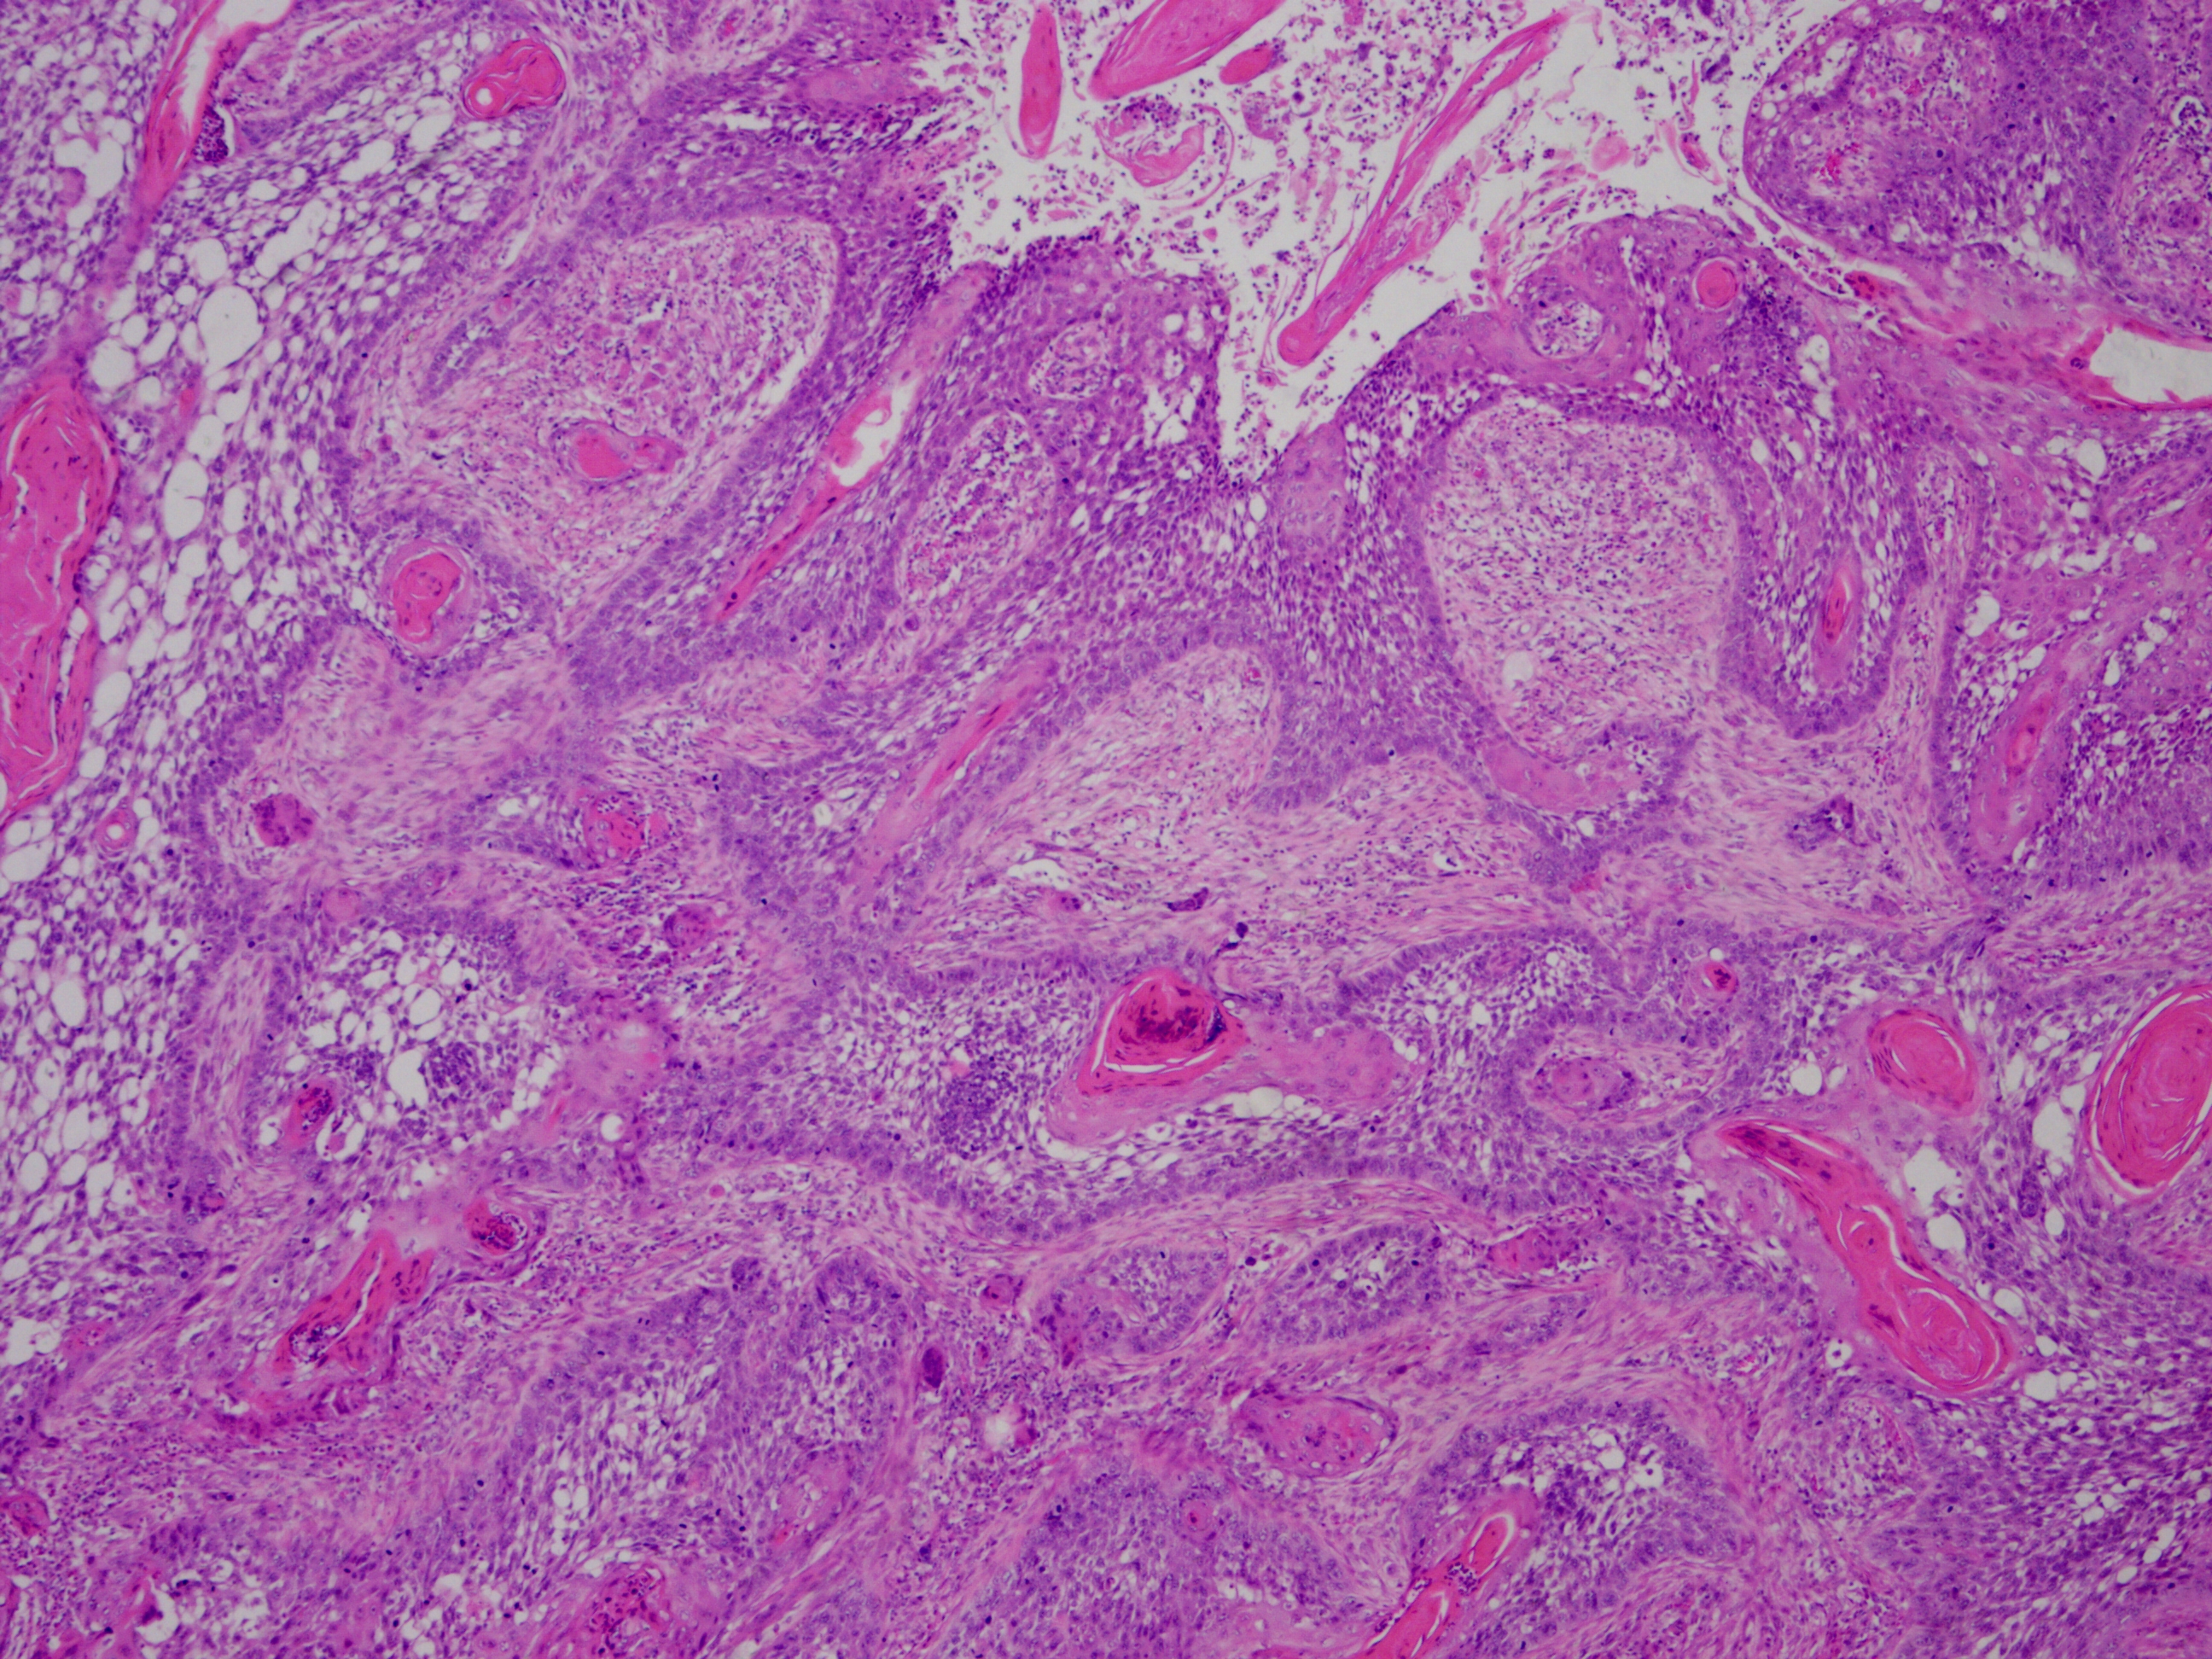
View 1: original magnification x40.
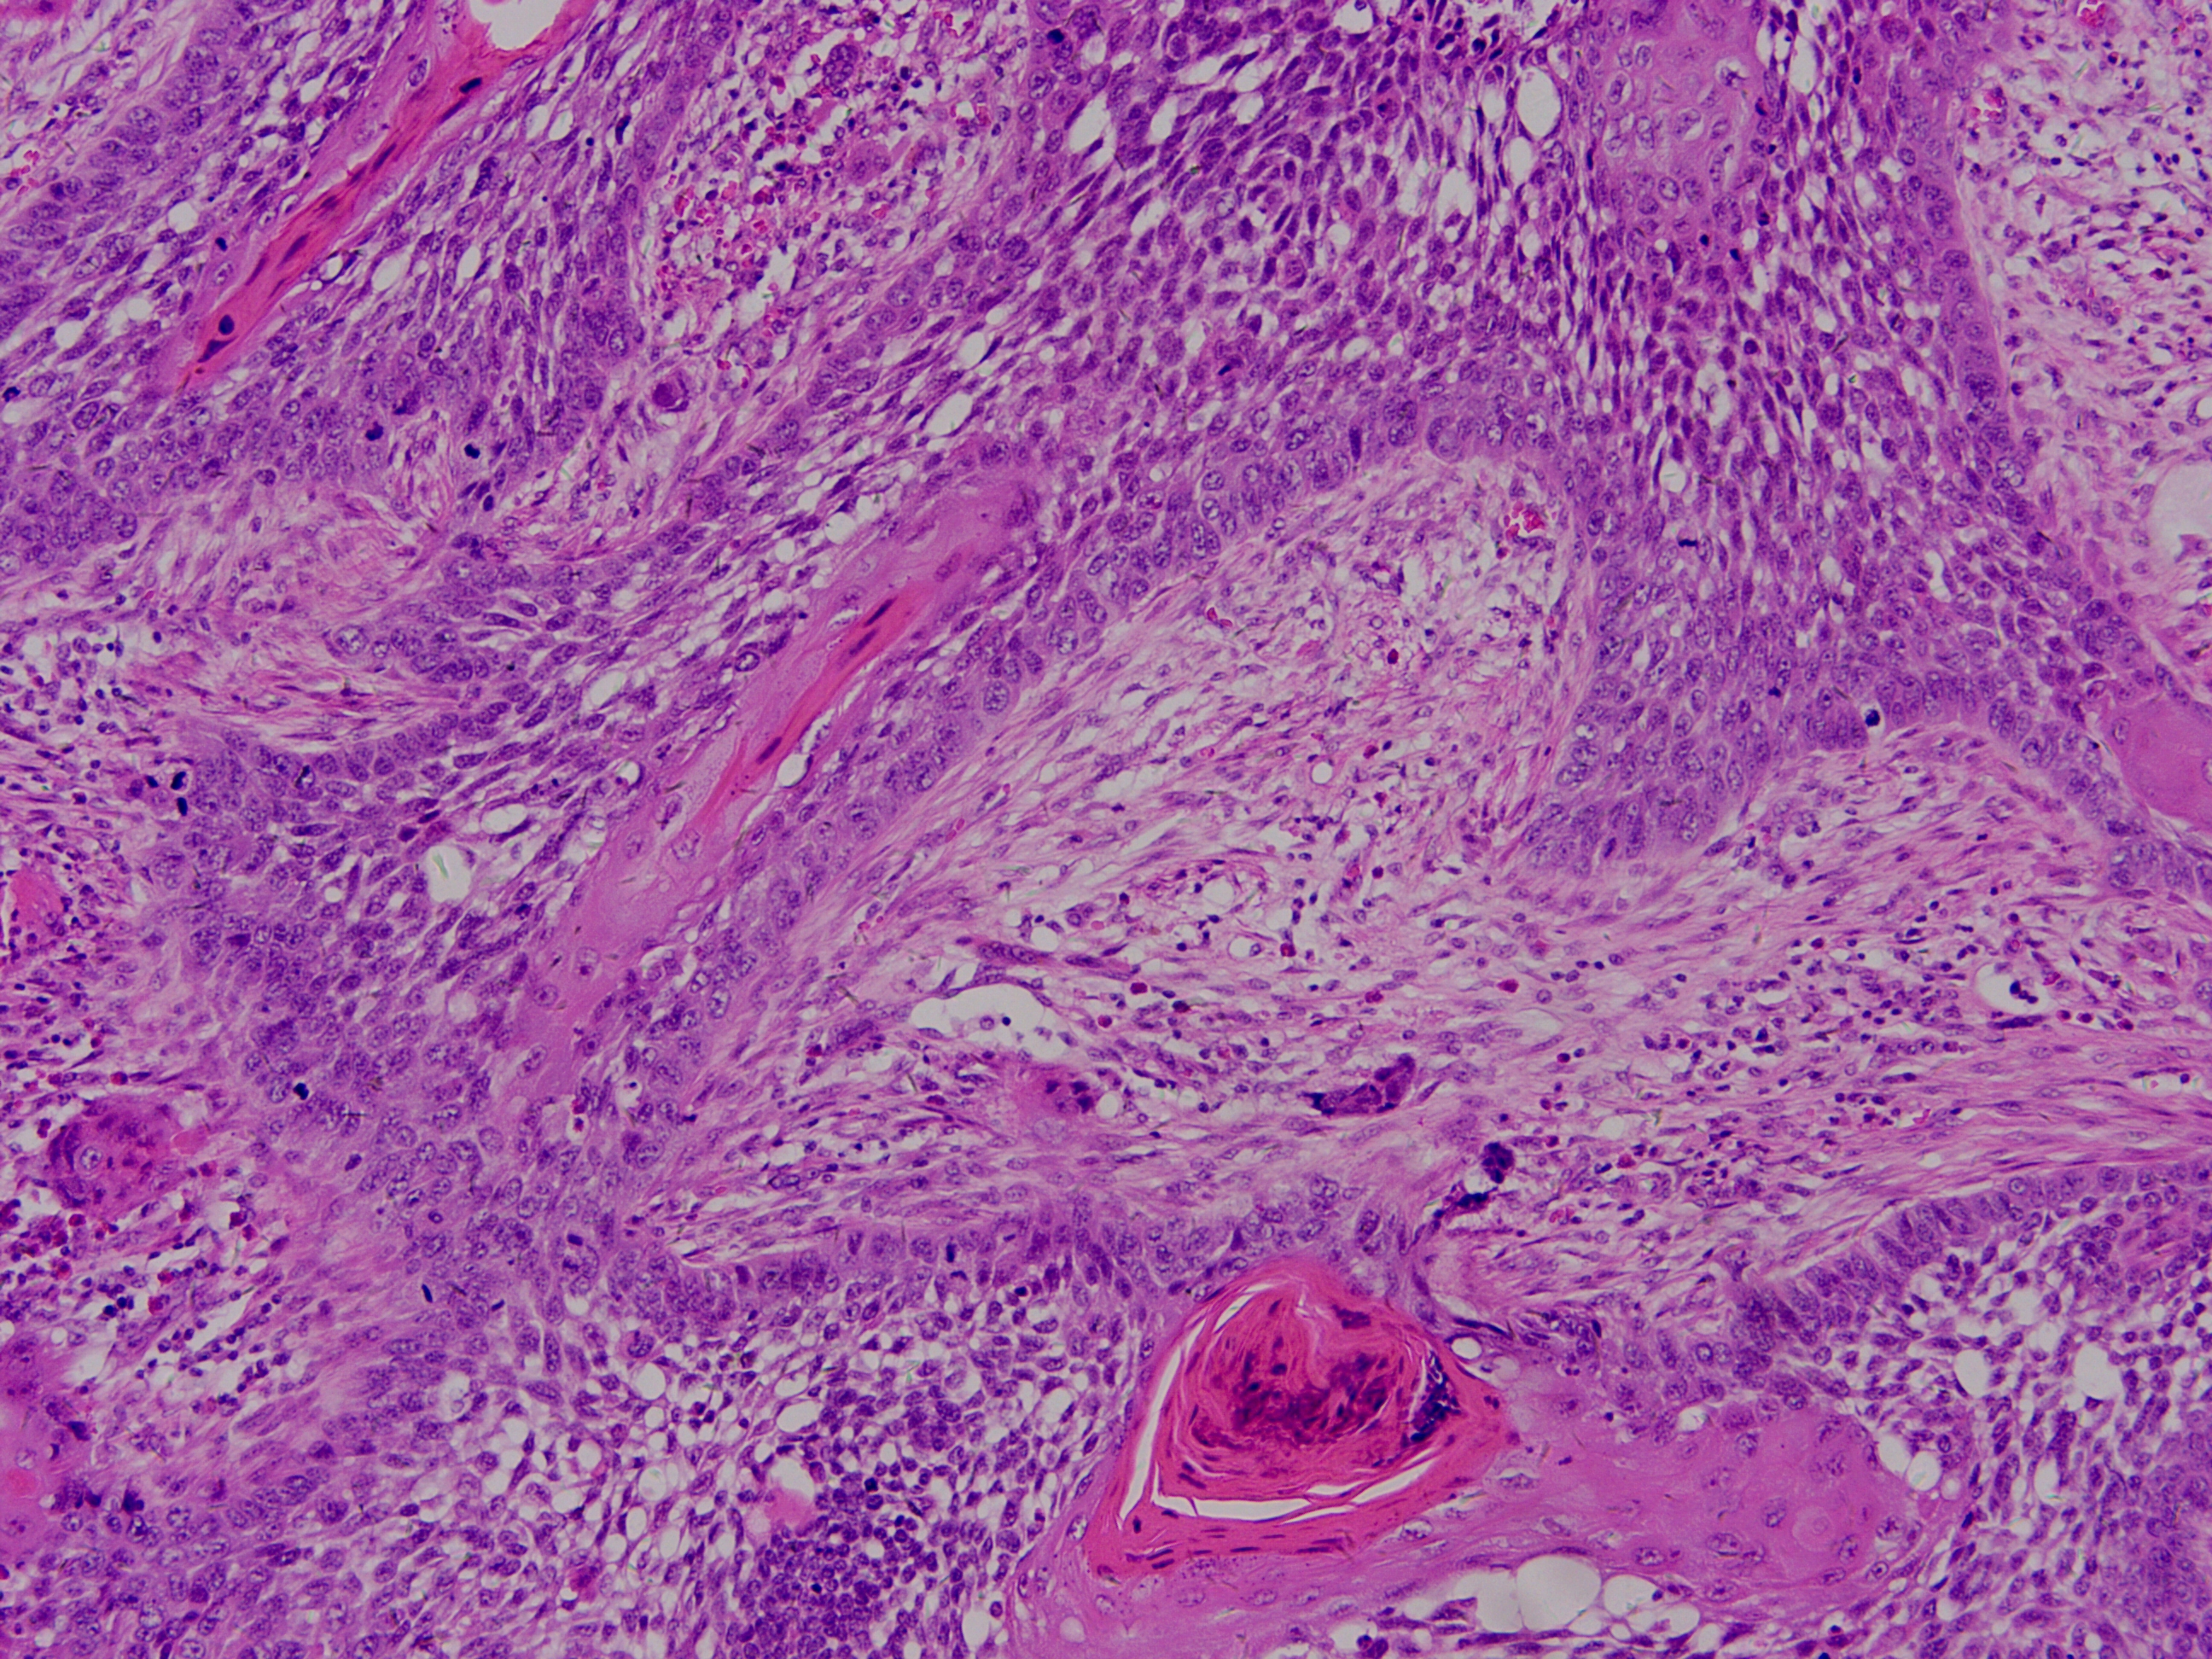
View 2: original magnification x100.
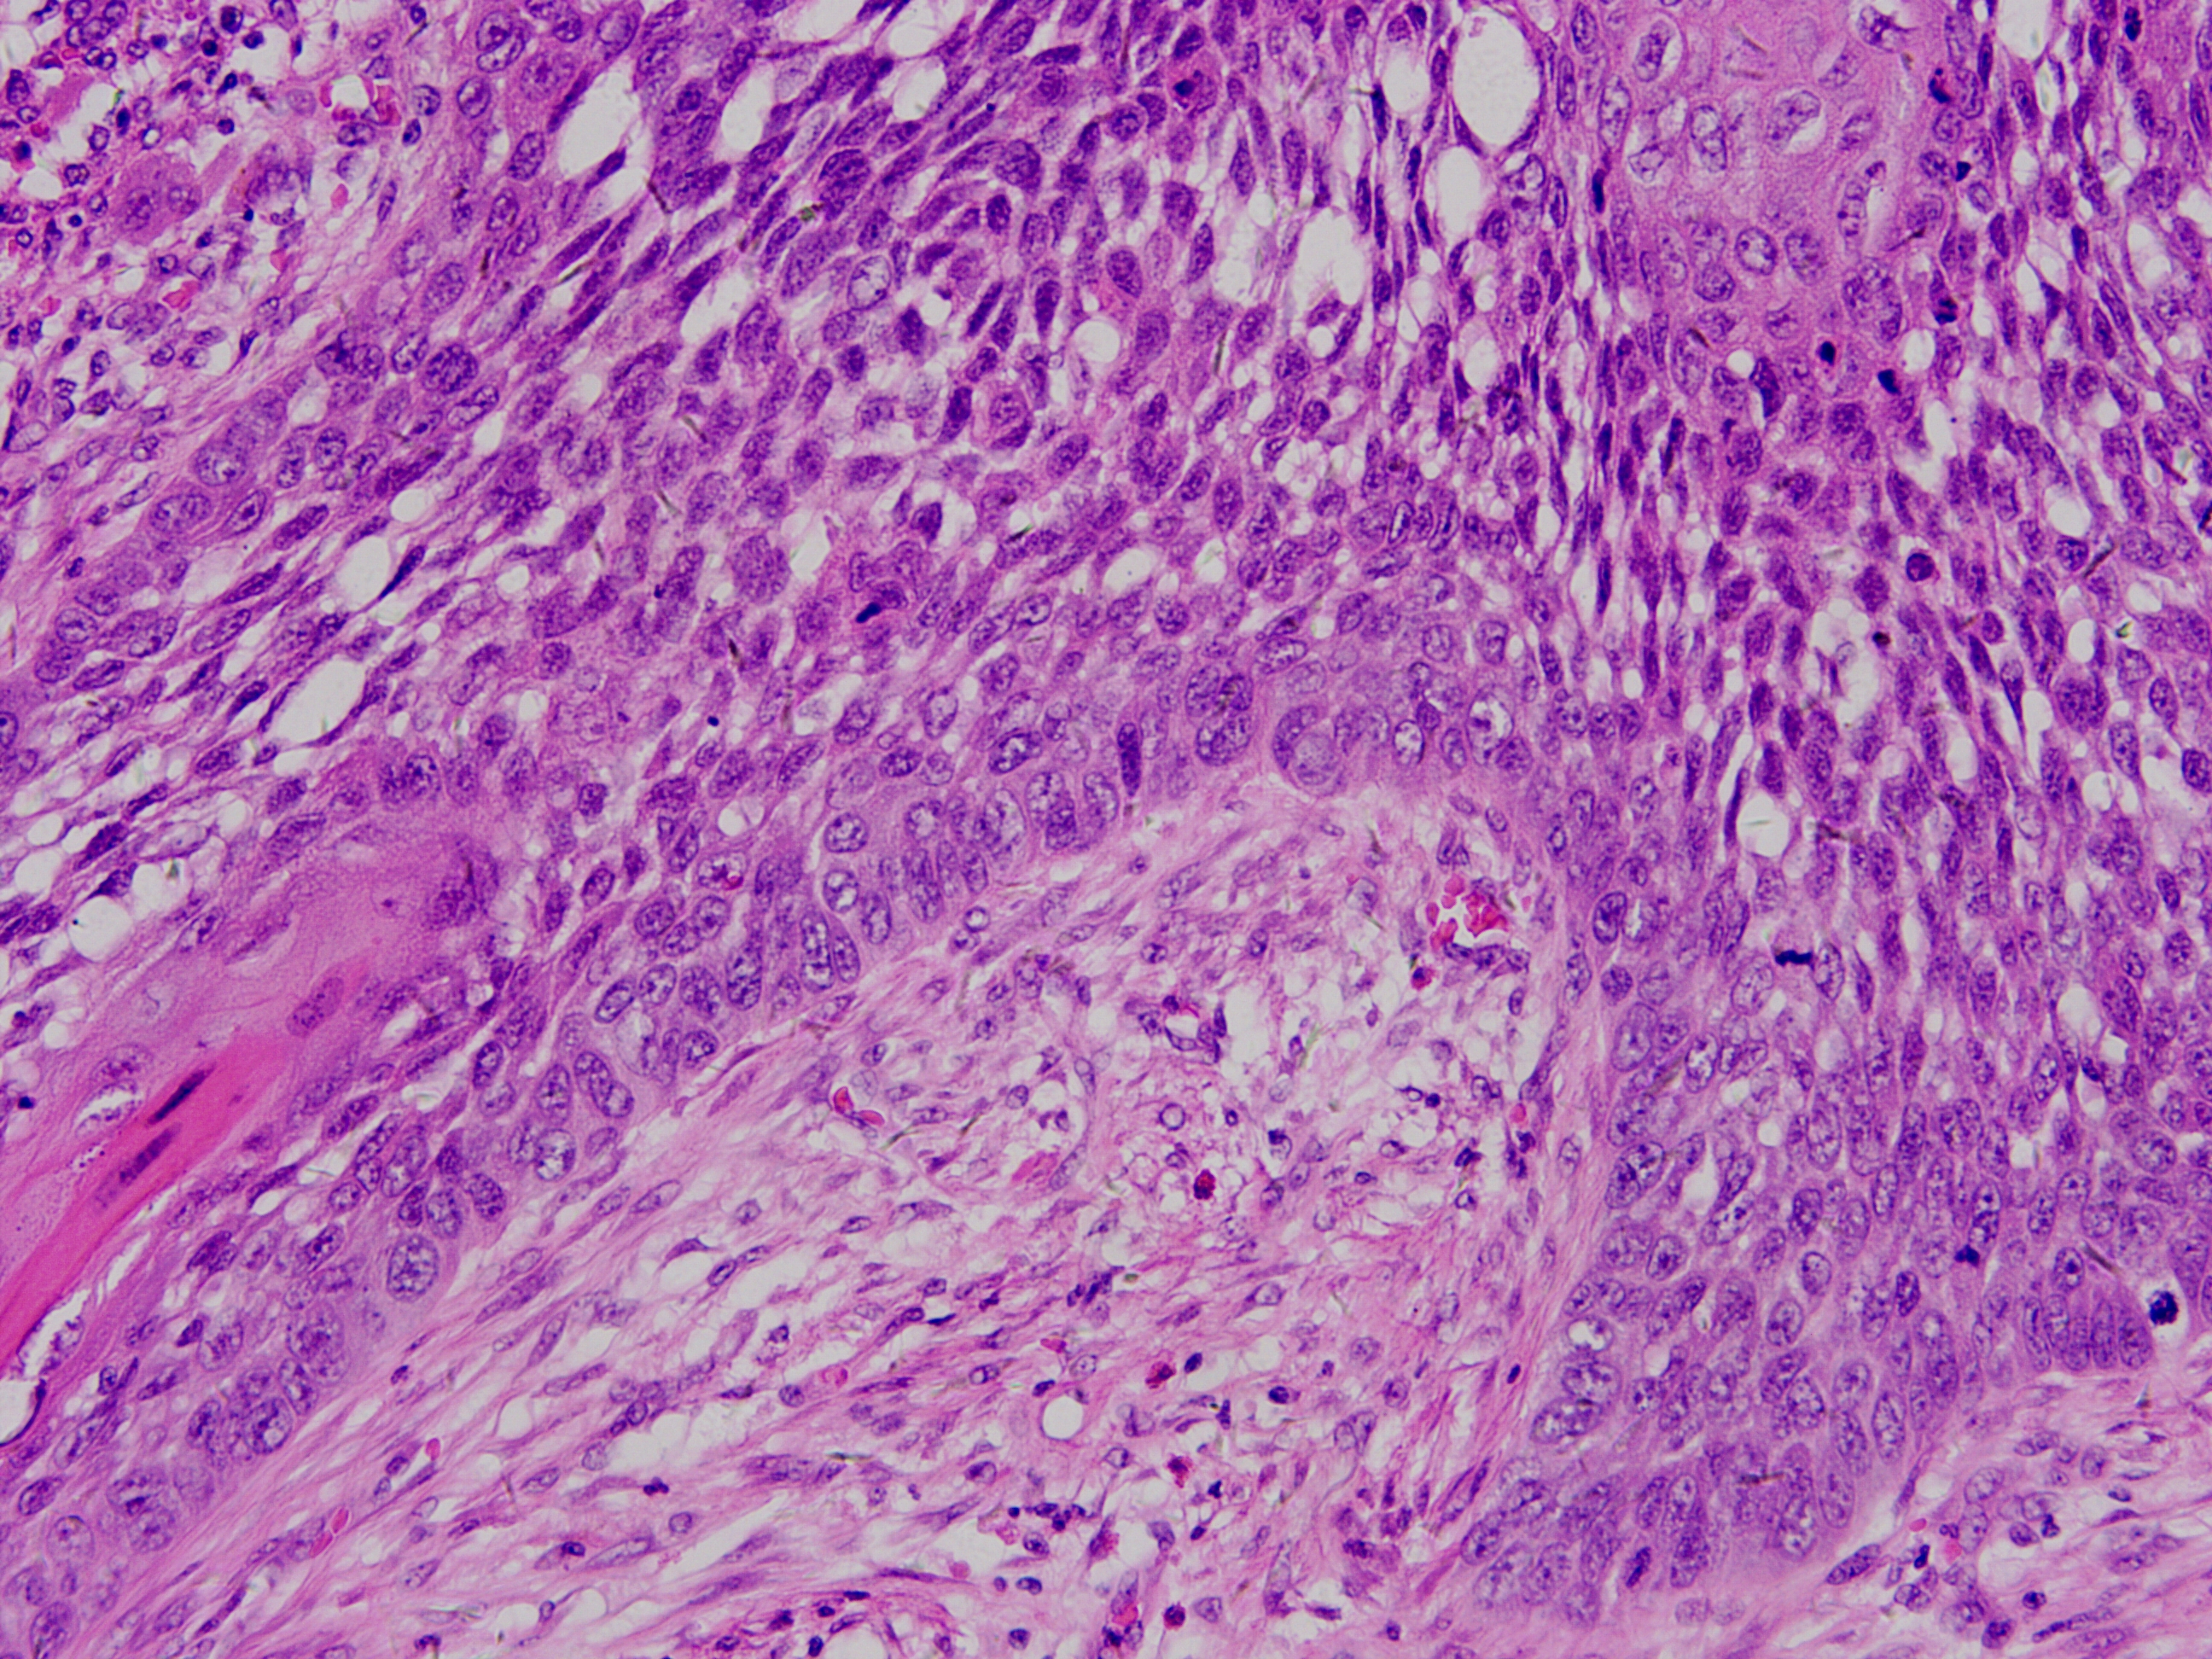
View 3: original magnification x200.
Paraffin section from the tongue, H&E: three views of one area from the tumor core.
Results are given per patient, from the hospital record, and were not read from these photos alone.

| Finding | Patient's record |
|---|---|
| Diagnosis | oral squamous cell carcinoma |
| Differentiation | moderately differentiated |
| Perineural invasion | not recorded |
| Intravascular tumor emboli | not recorded |
| Lymph node metastasis | not recorded |
| Resection margin | clear of tumor |